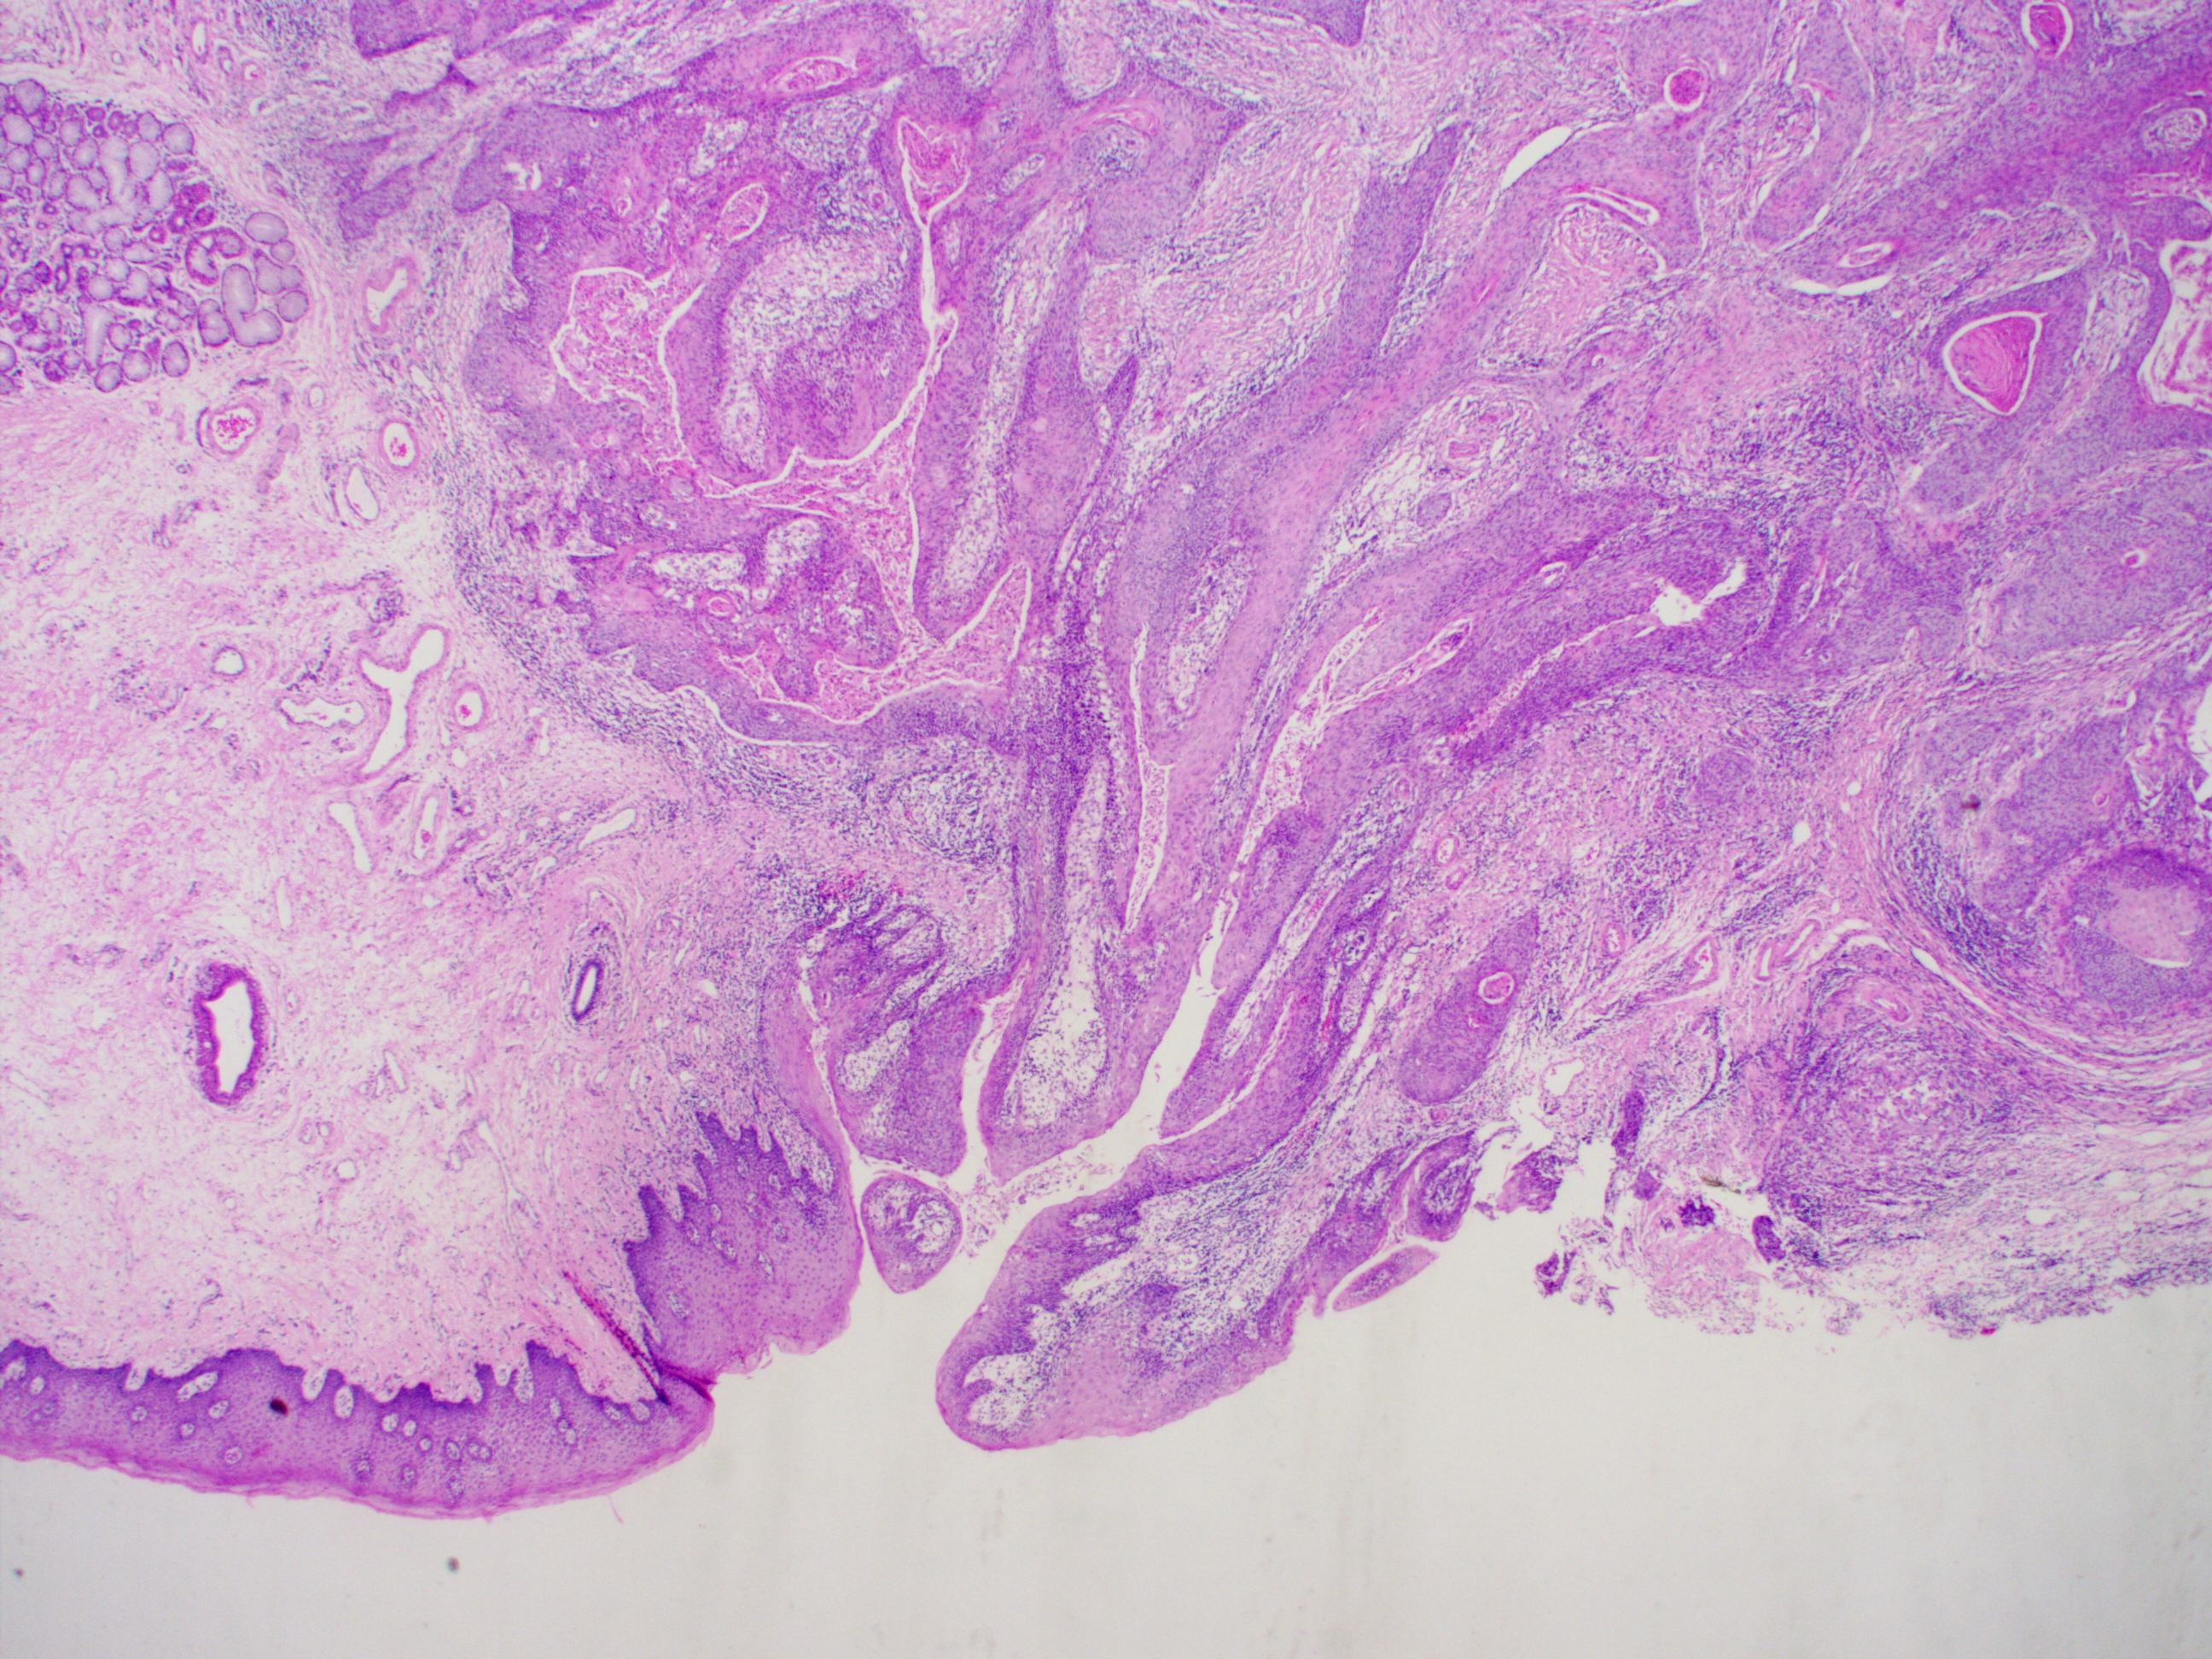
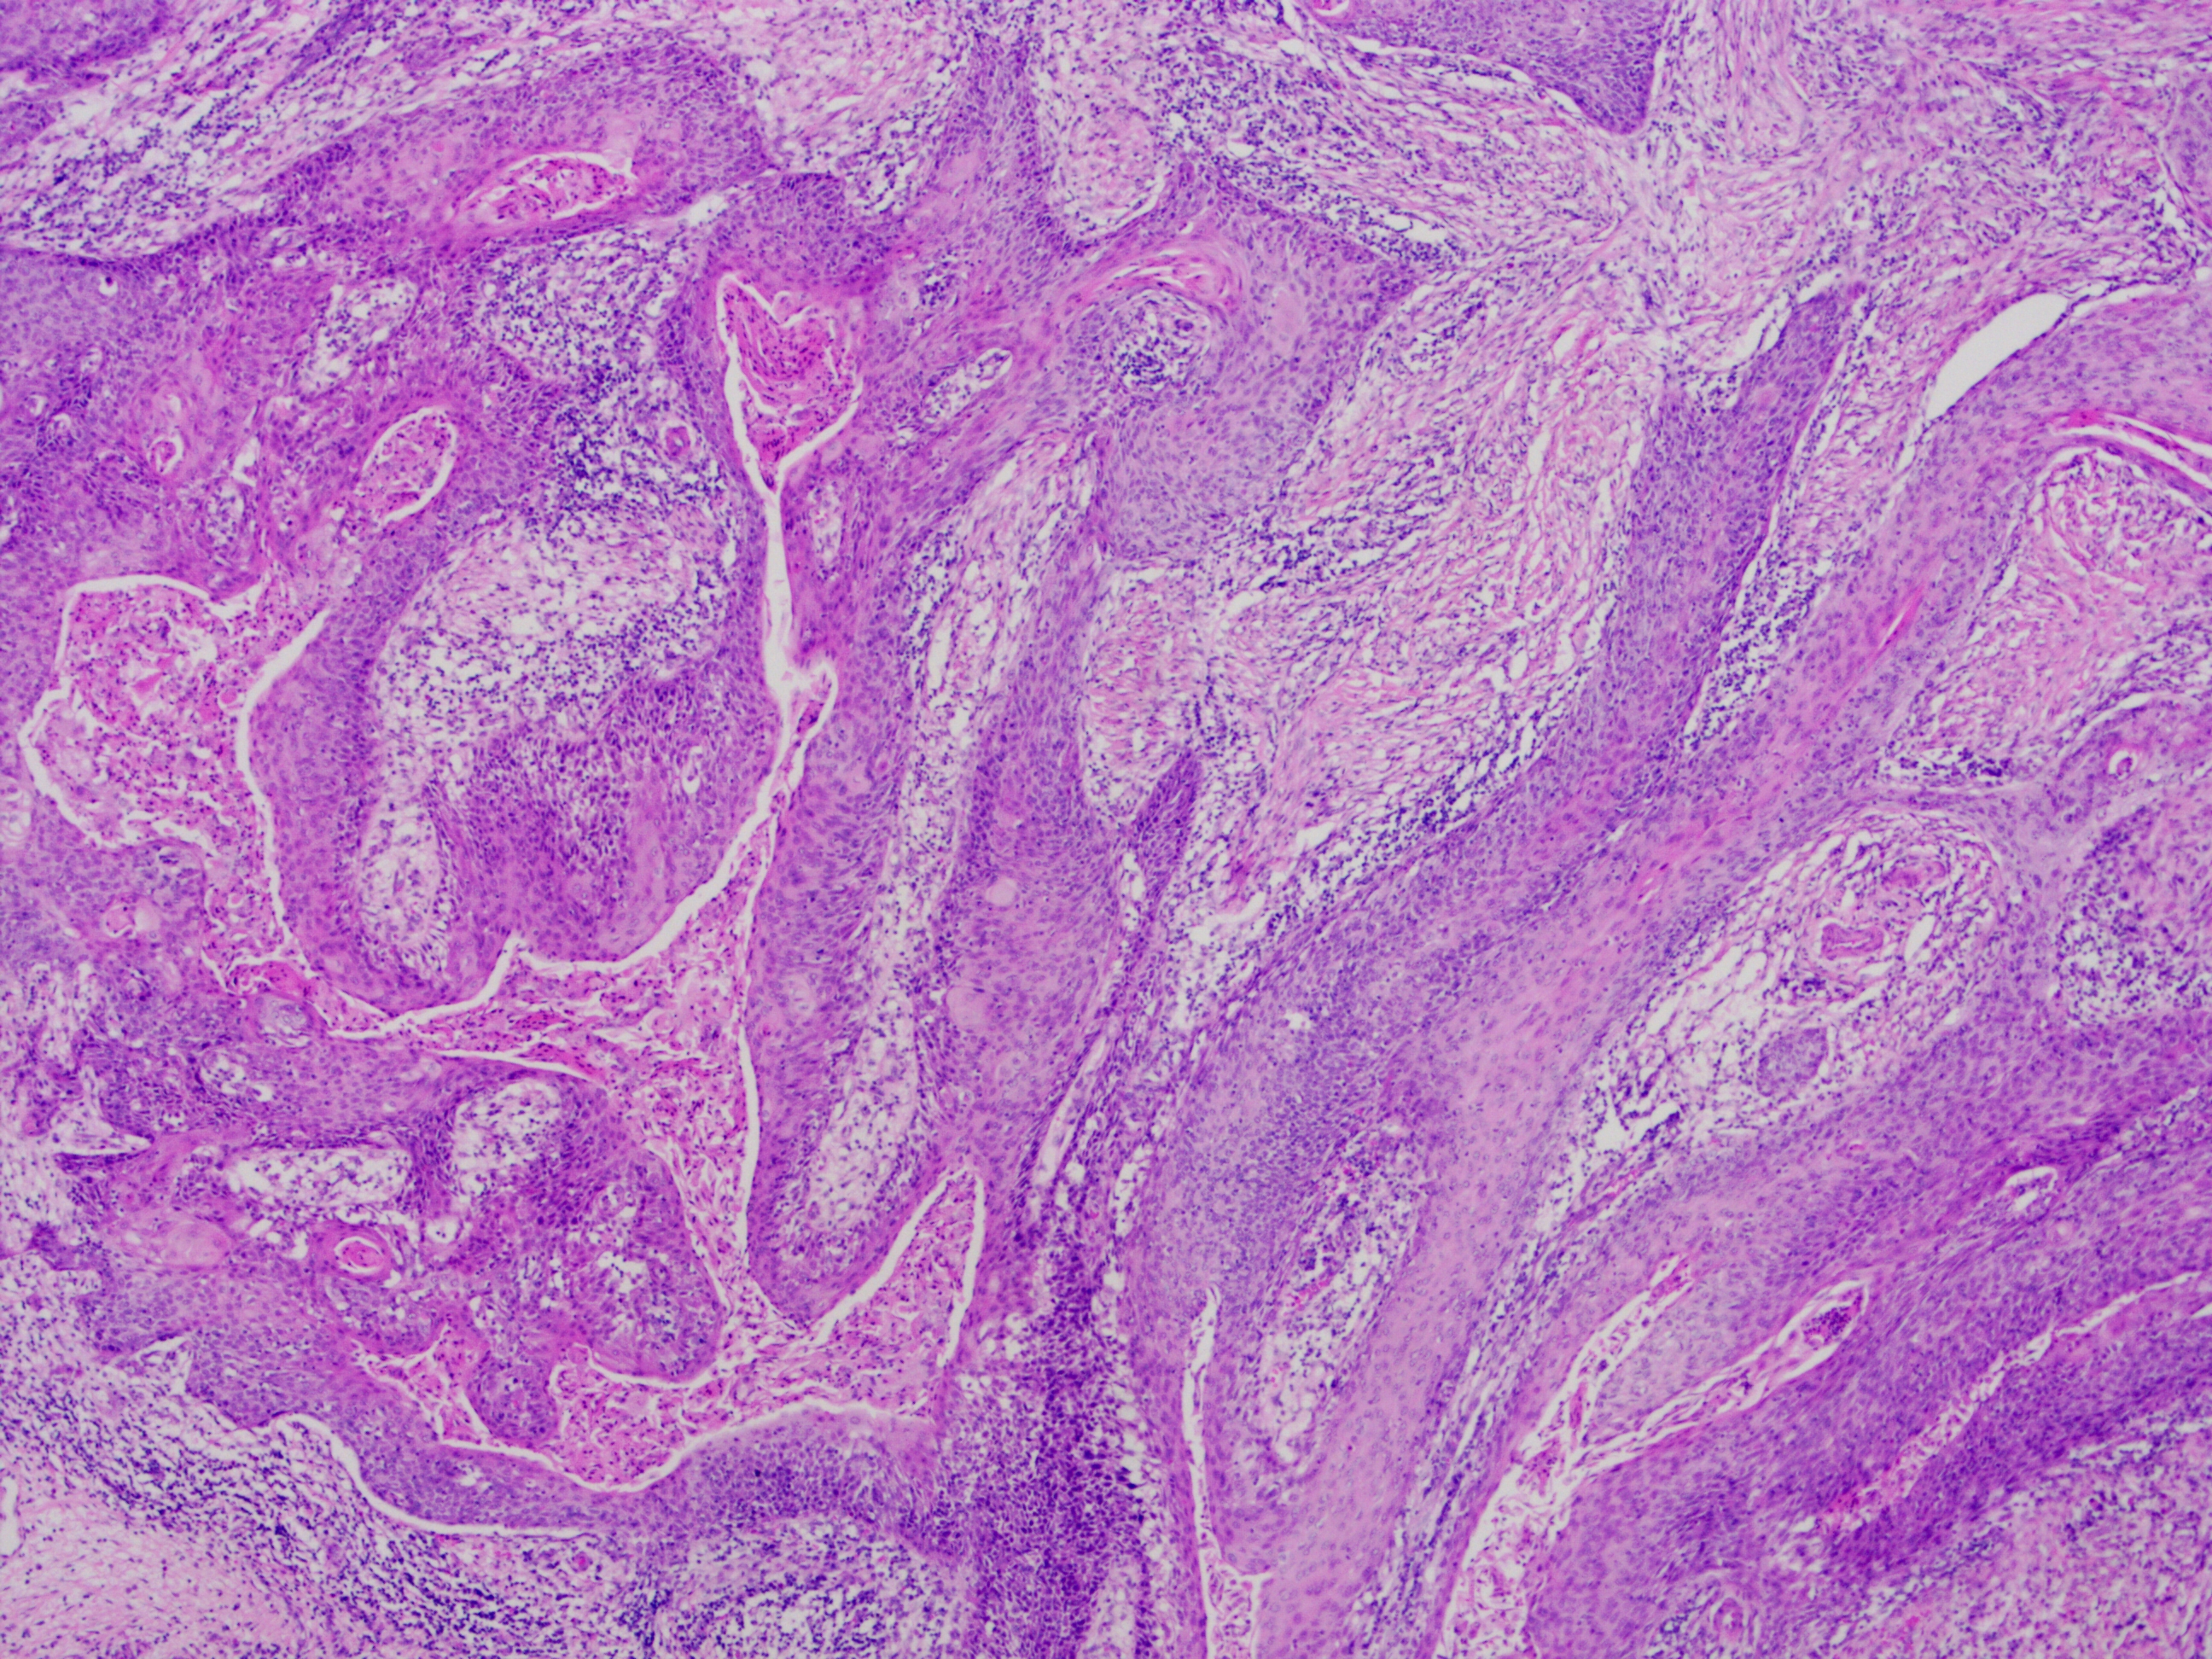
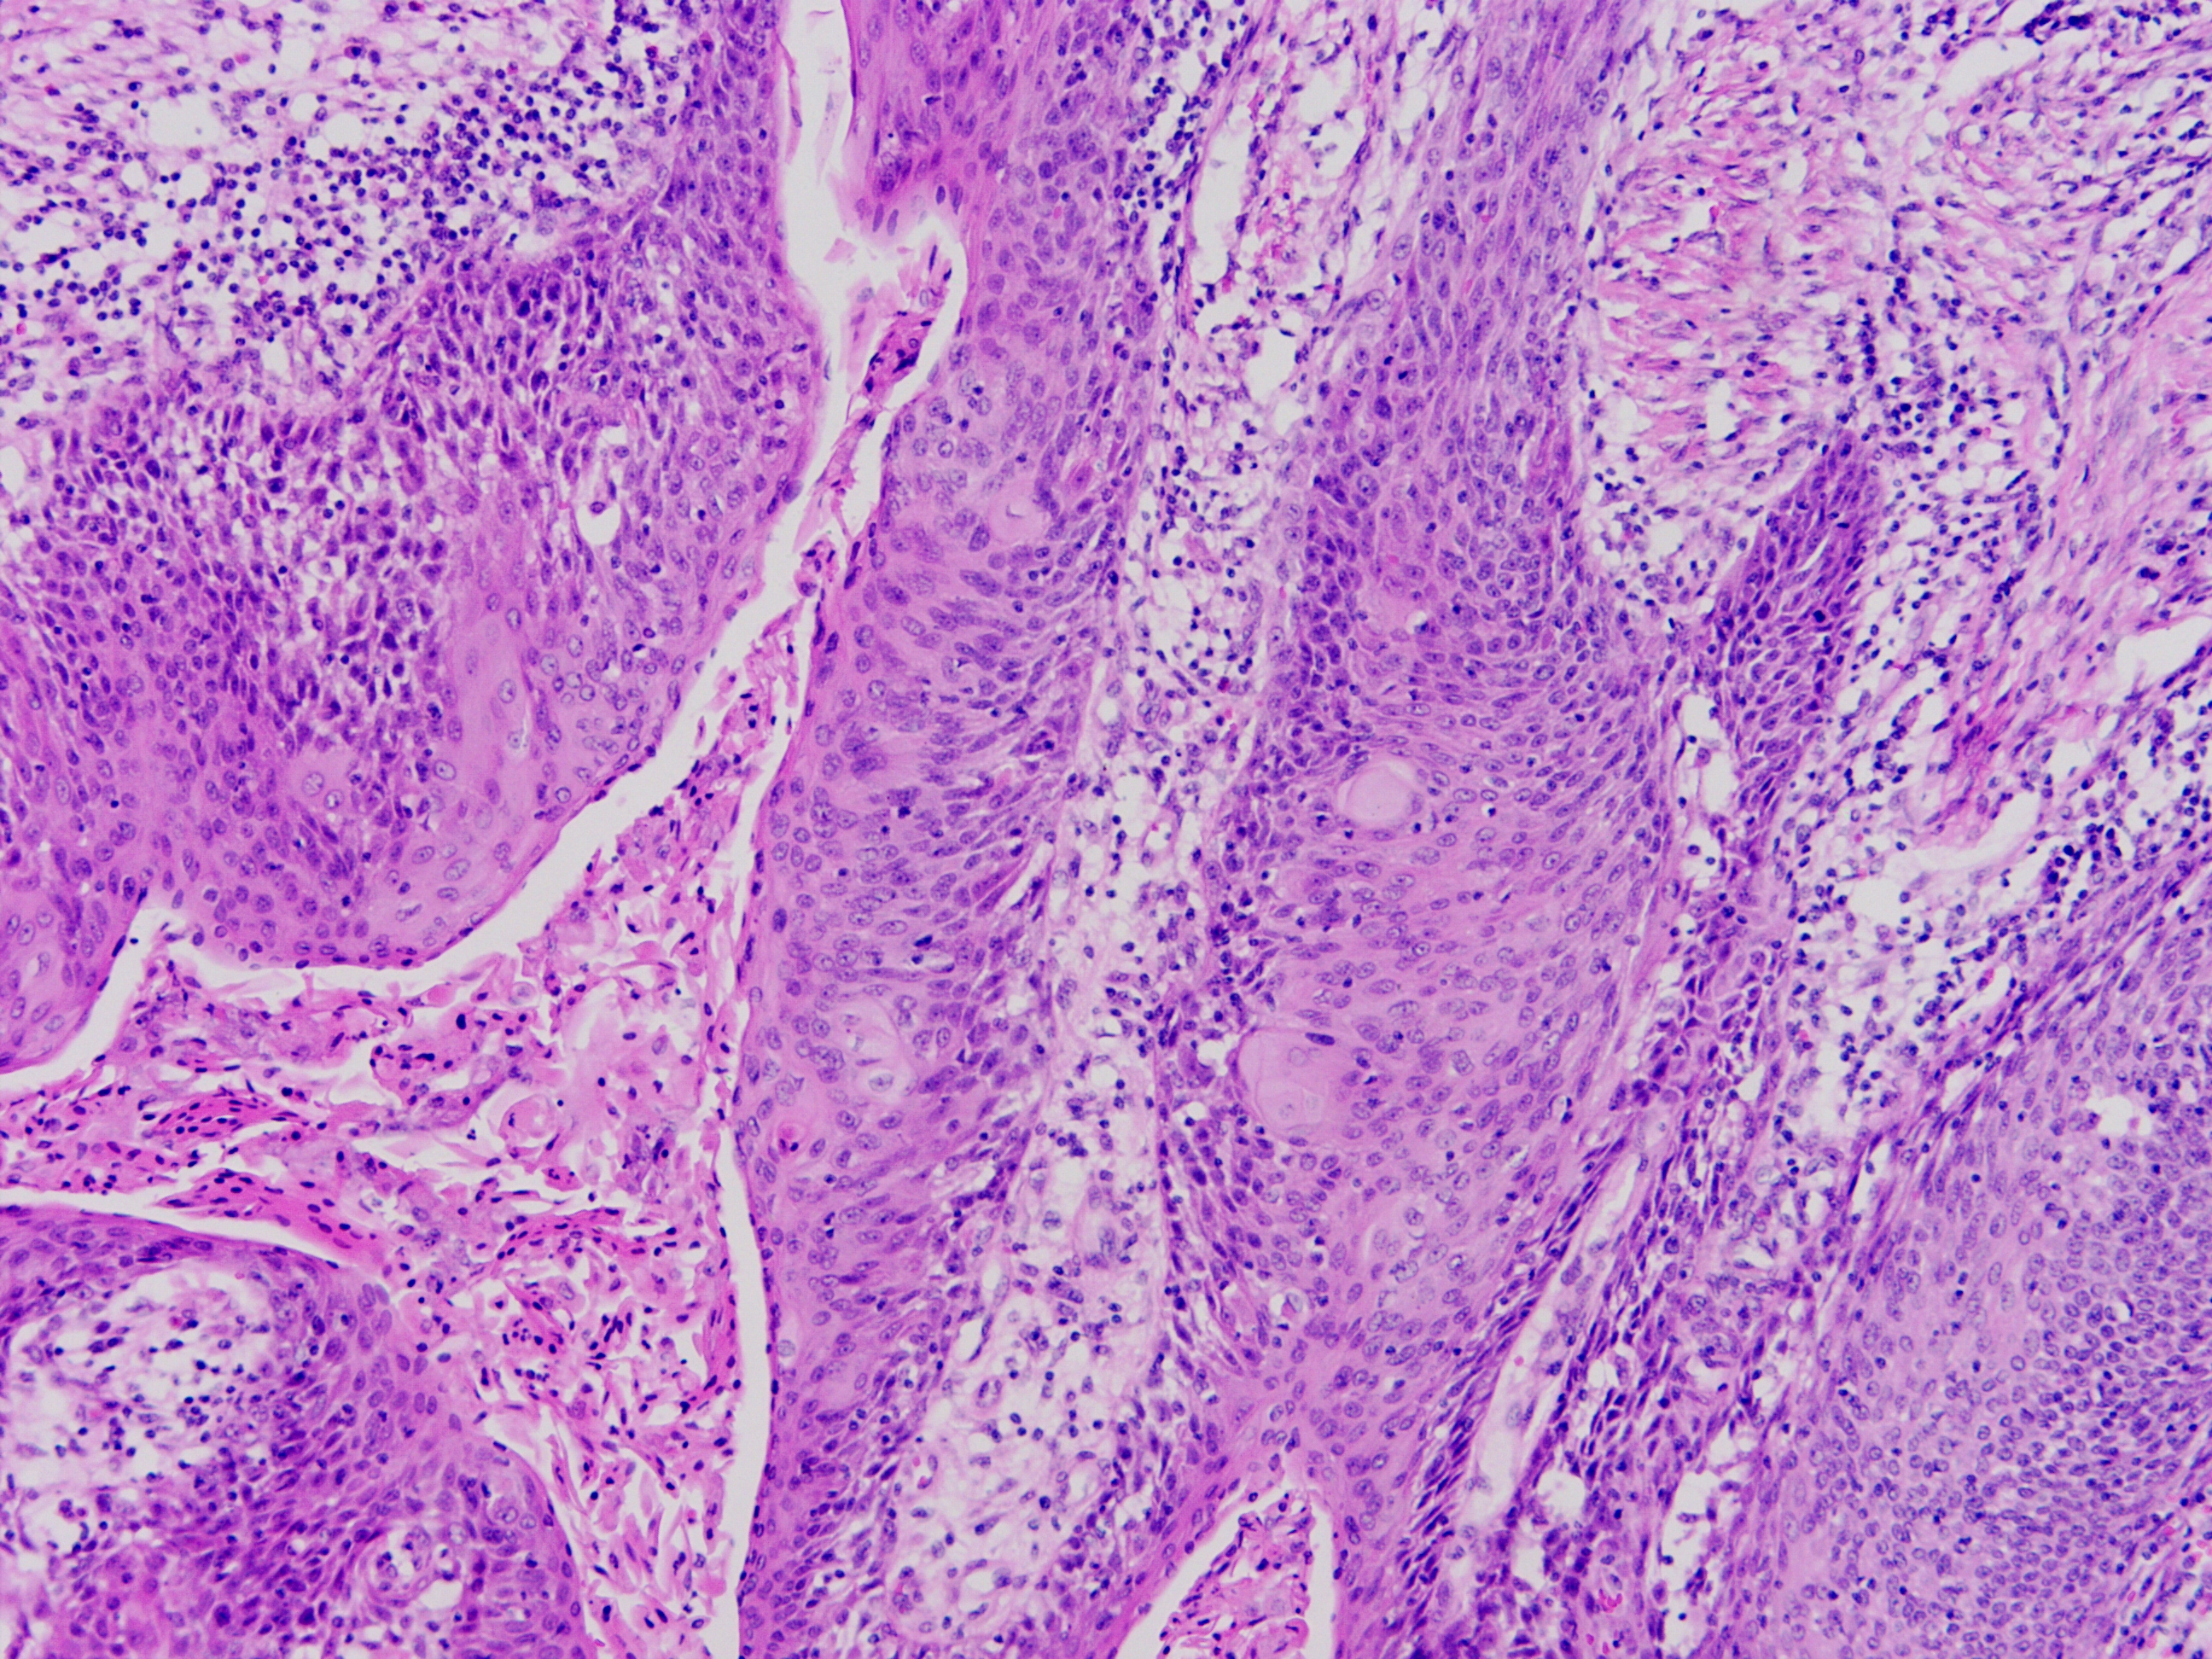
Formalin-fixed, paraffin-embedded tissue from the tongue, stained with H&E; three views of one area from the tumor at ×20, ×40 and ×100, in that order.
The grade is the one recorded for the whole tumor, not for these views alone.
The recorded diagnosis is moderately differentiated squamous cell carcinoma of the tongue.